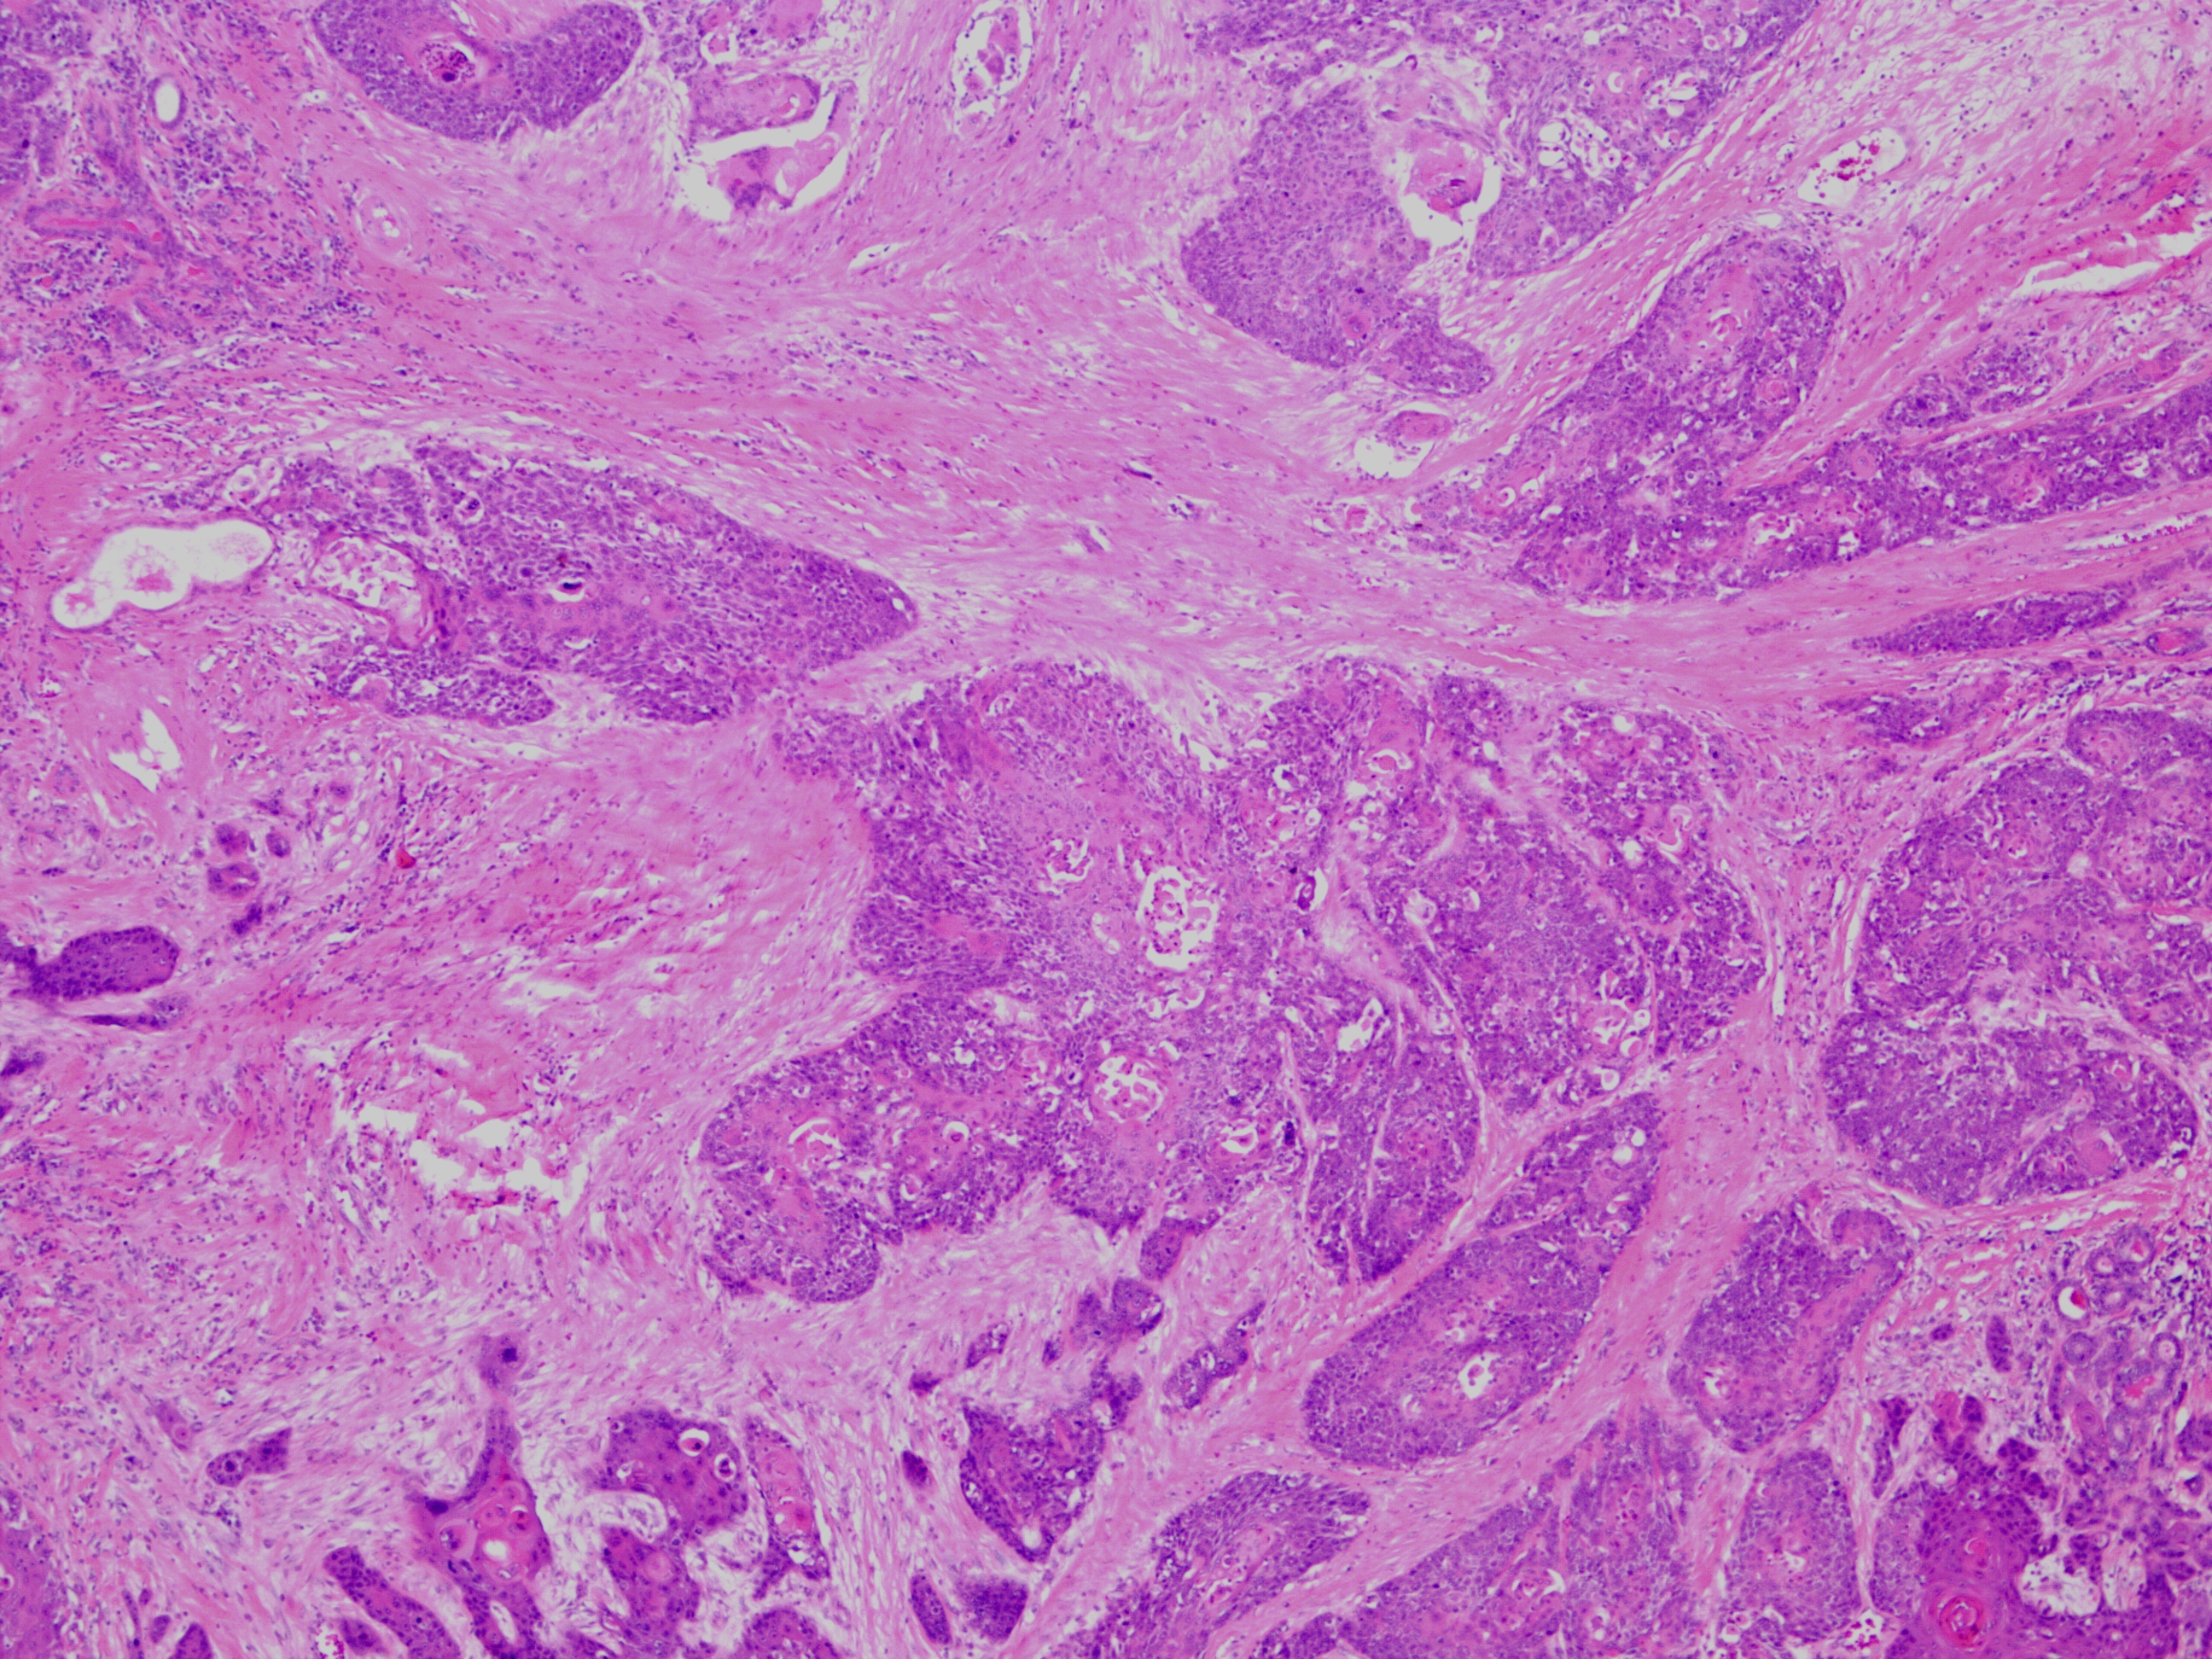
Image 1: H&E stain, 4× objective.
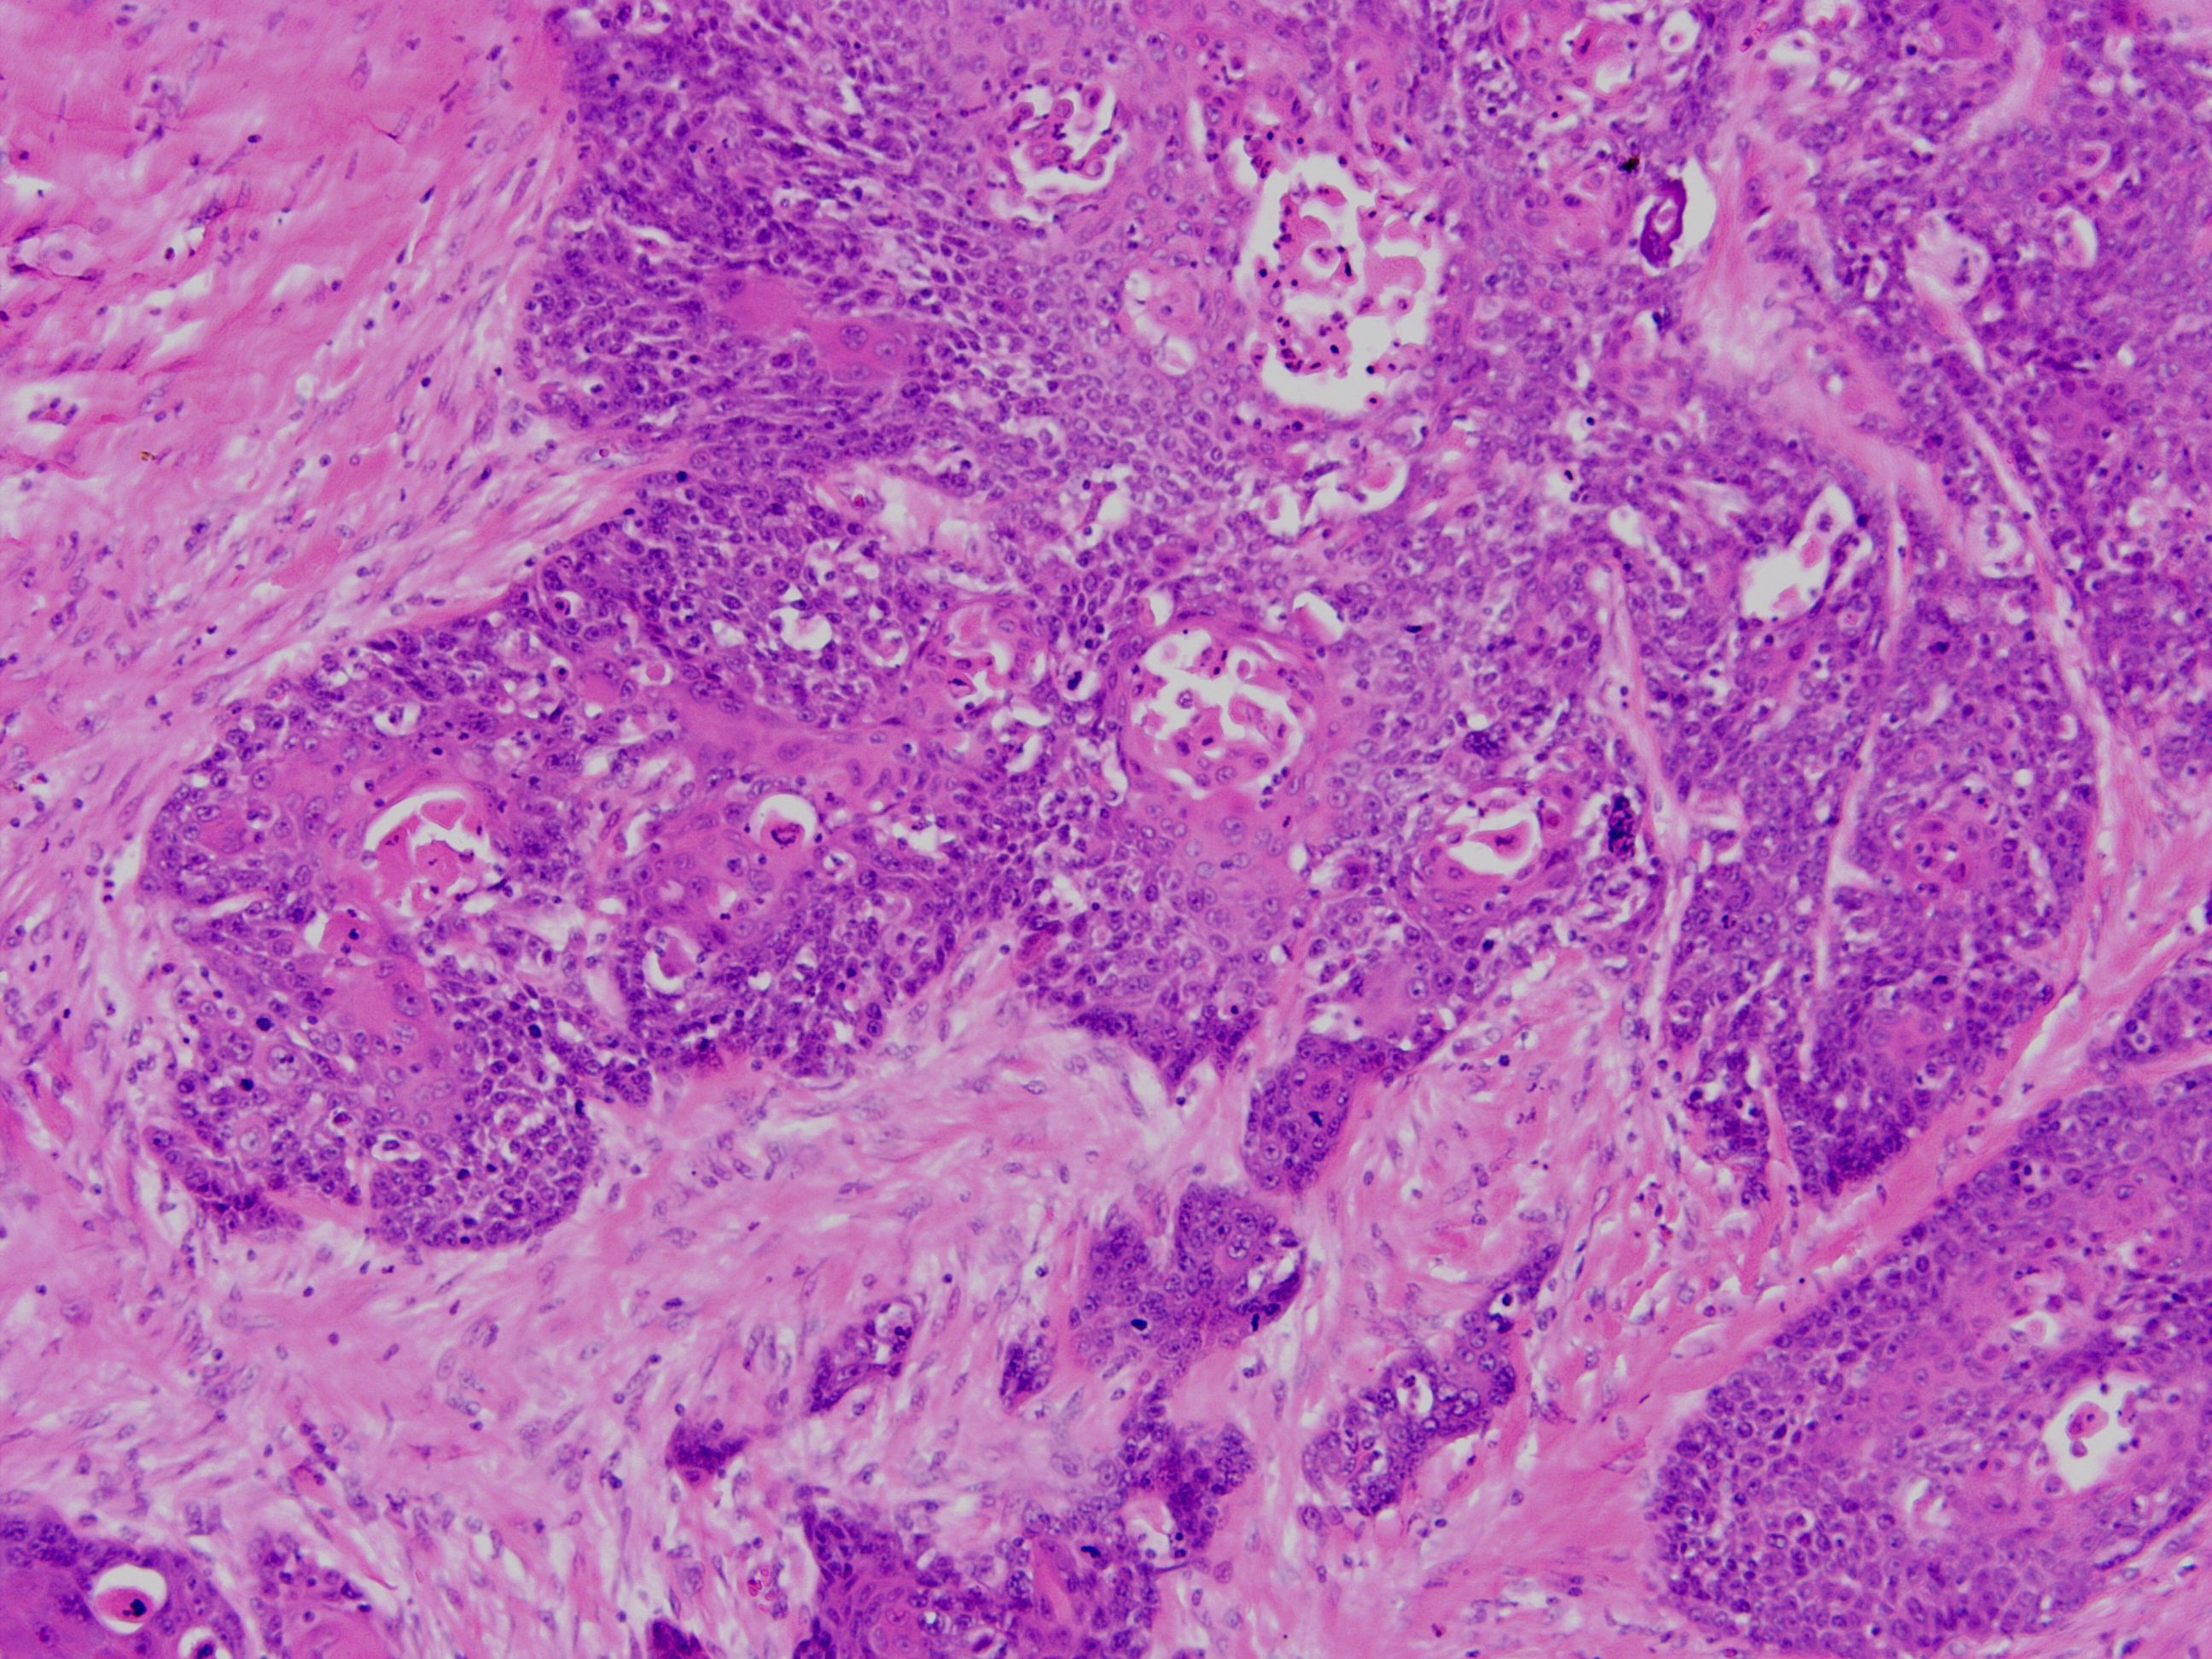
Image 2: H&E stain, 10× objective.
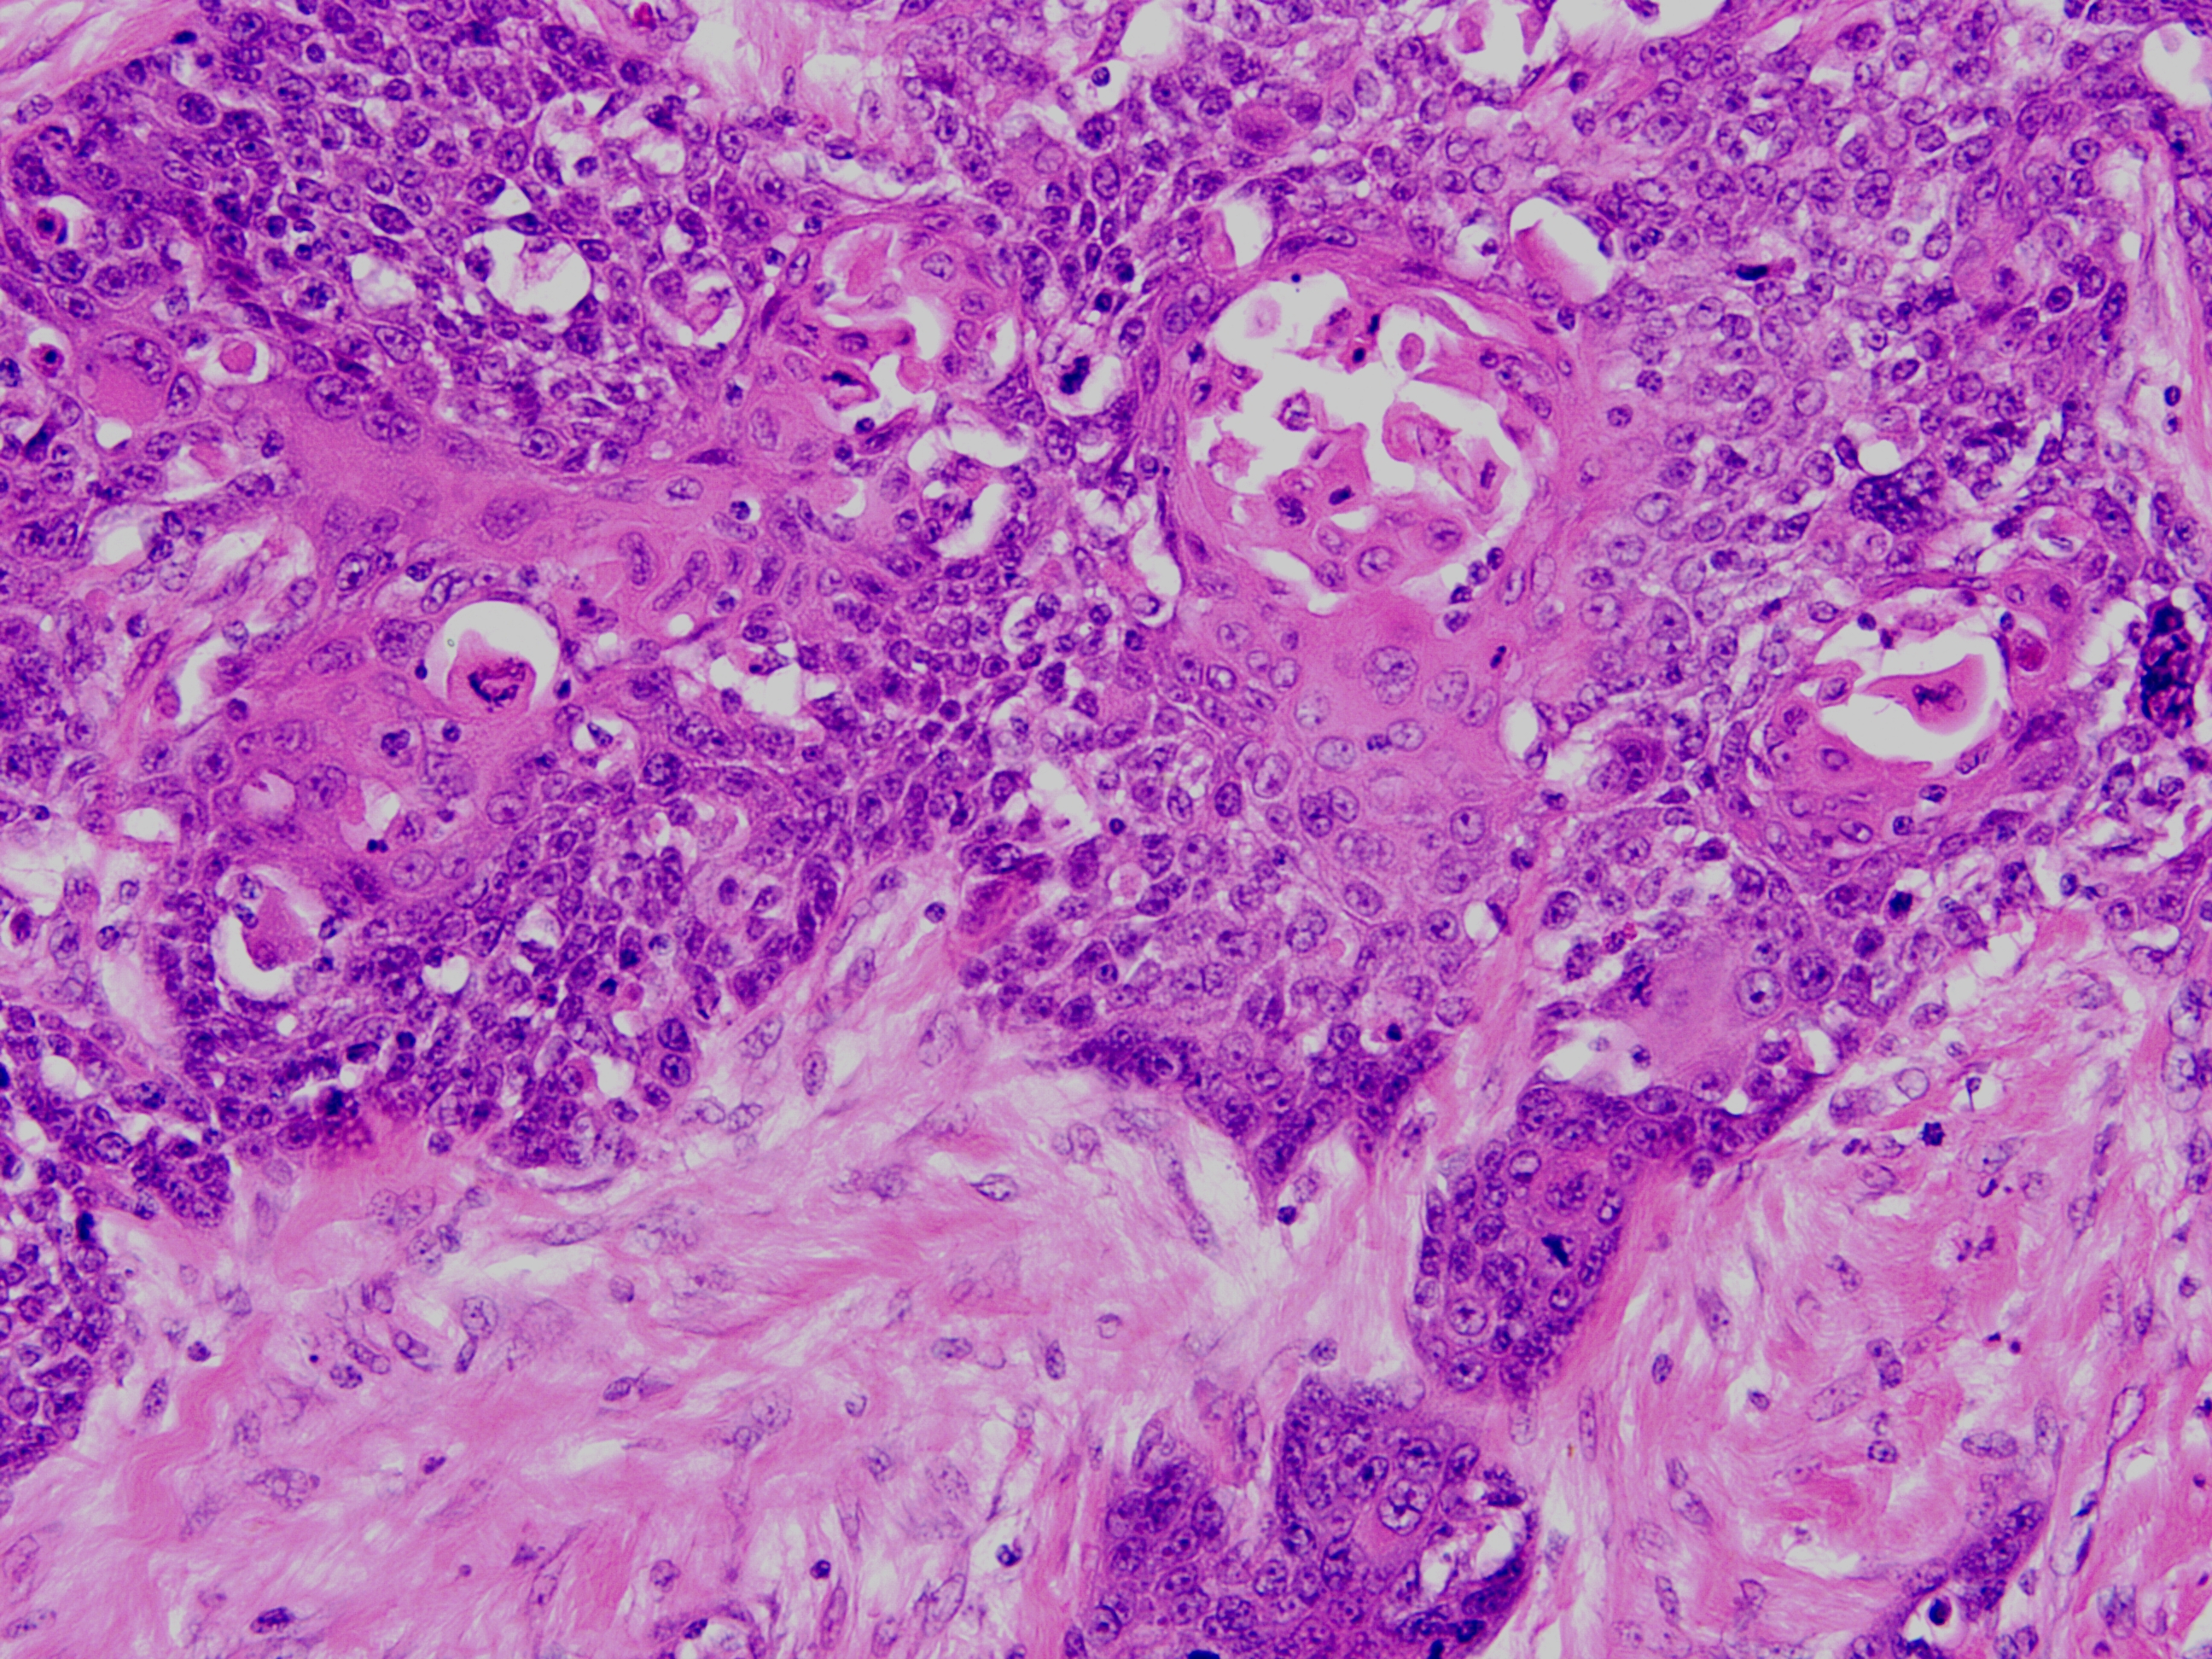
Image 3: H&E stain, 20× objective.
Histology of a lesion of the gingiva or jaw (H&E). The pathologist photographed the tumor core.
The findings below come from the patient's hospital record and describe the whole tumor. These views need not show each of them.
Diagnosis: oral squamous cell carcinoma
Differentiation: moderately differentiated
Perineural invasion: recorded
Vascular invasion: recorded
Lymph node metastasis: recorded
Resection margin: negative